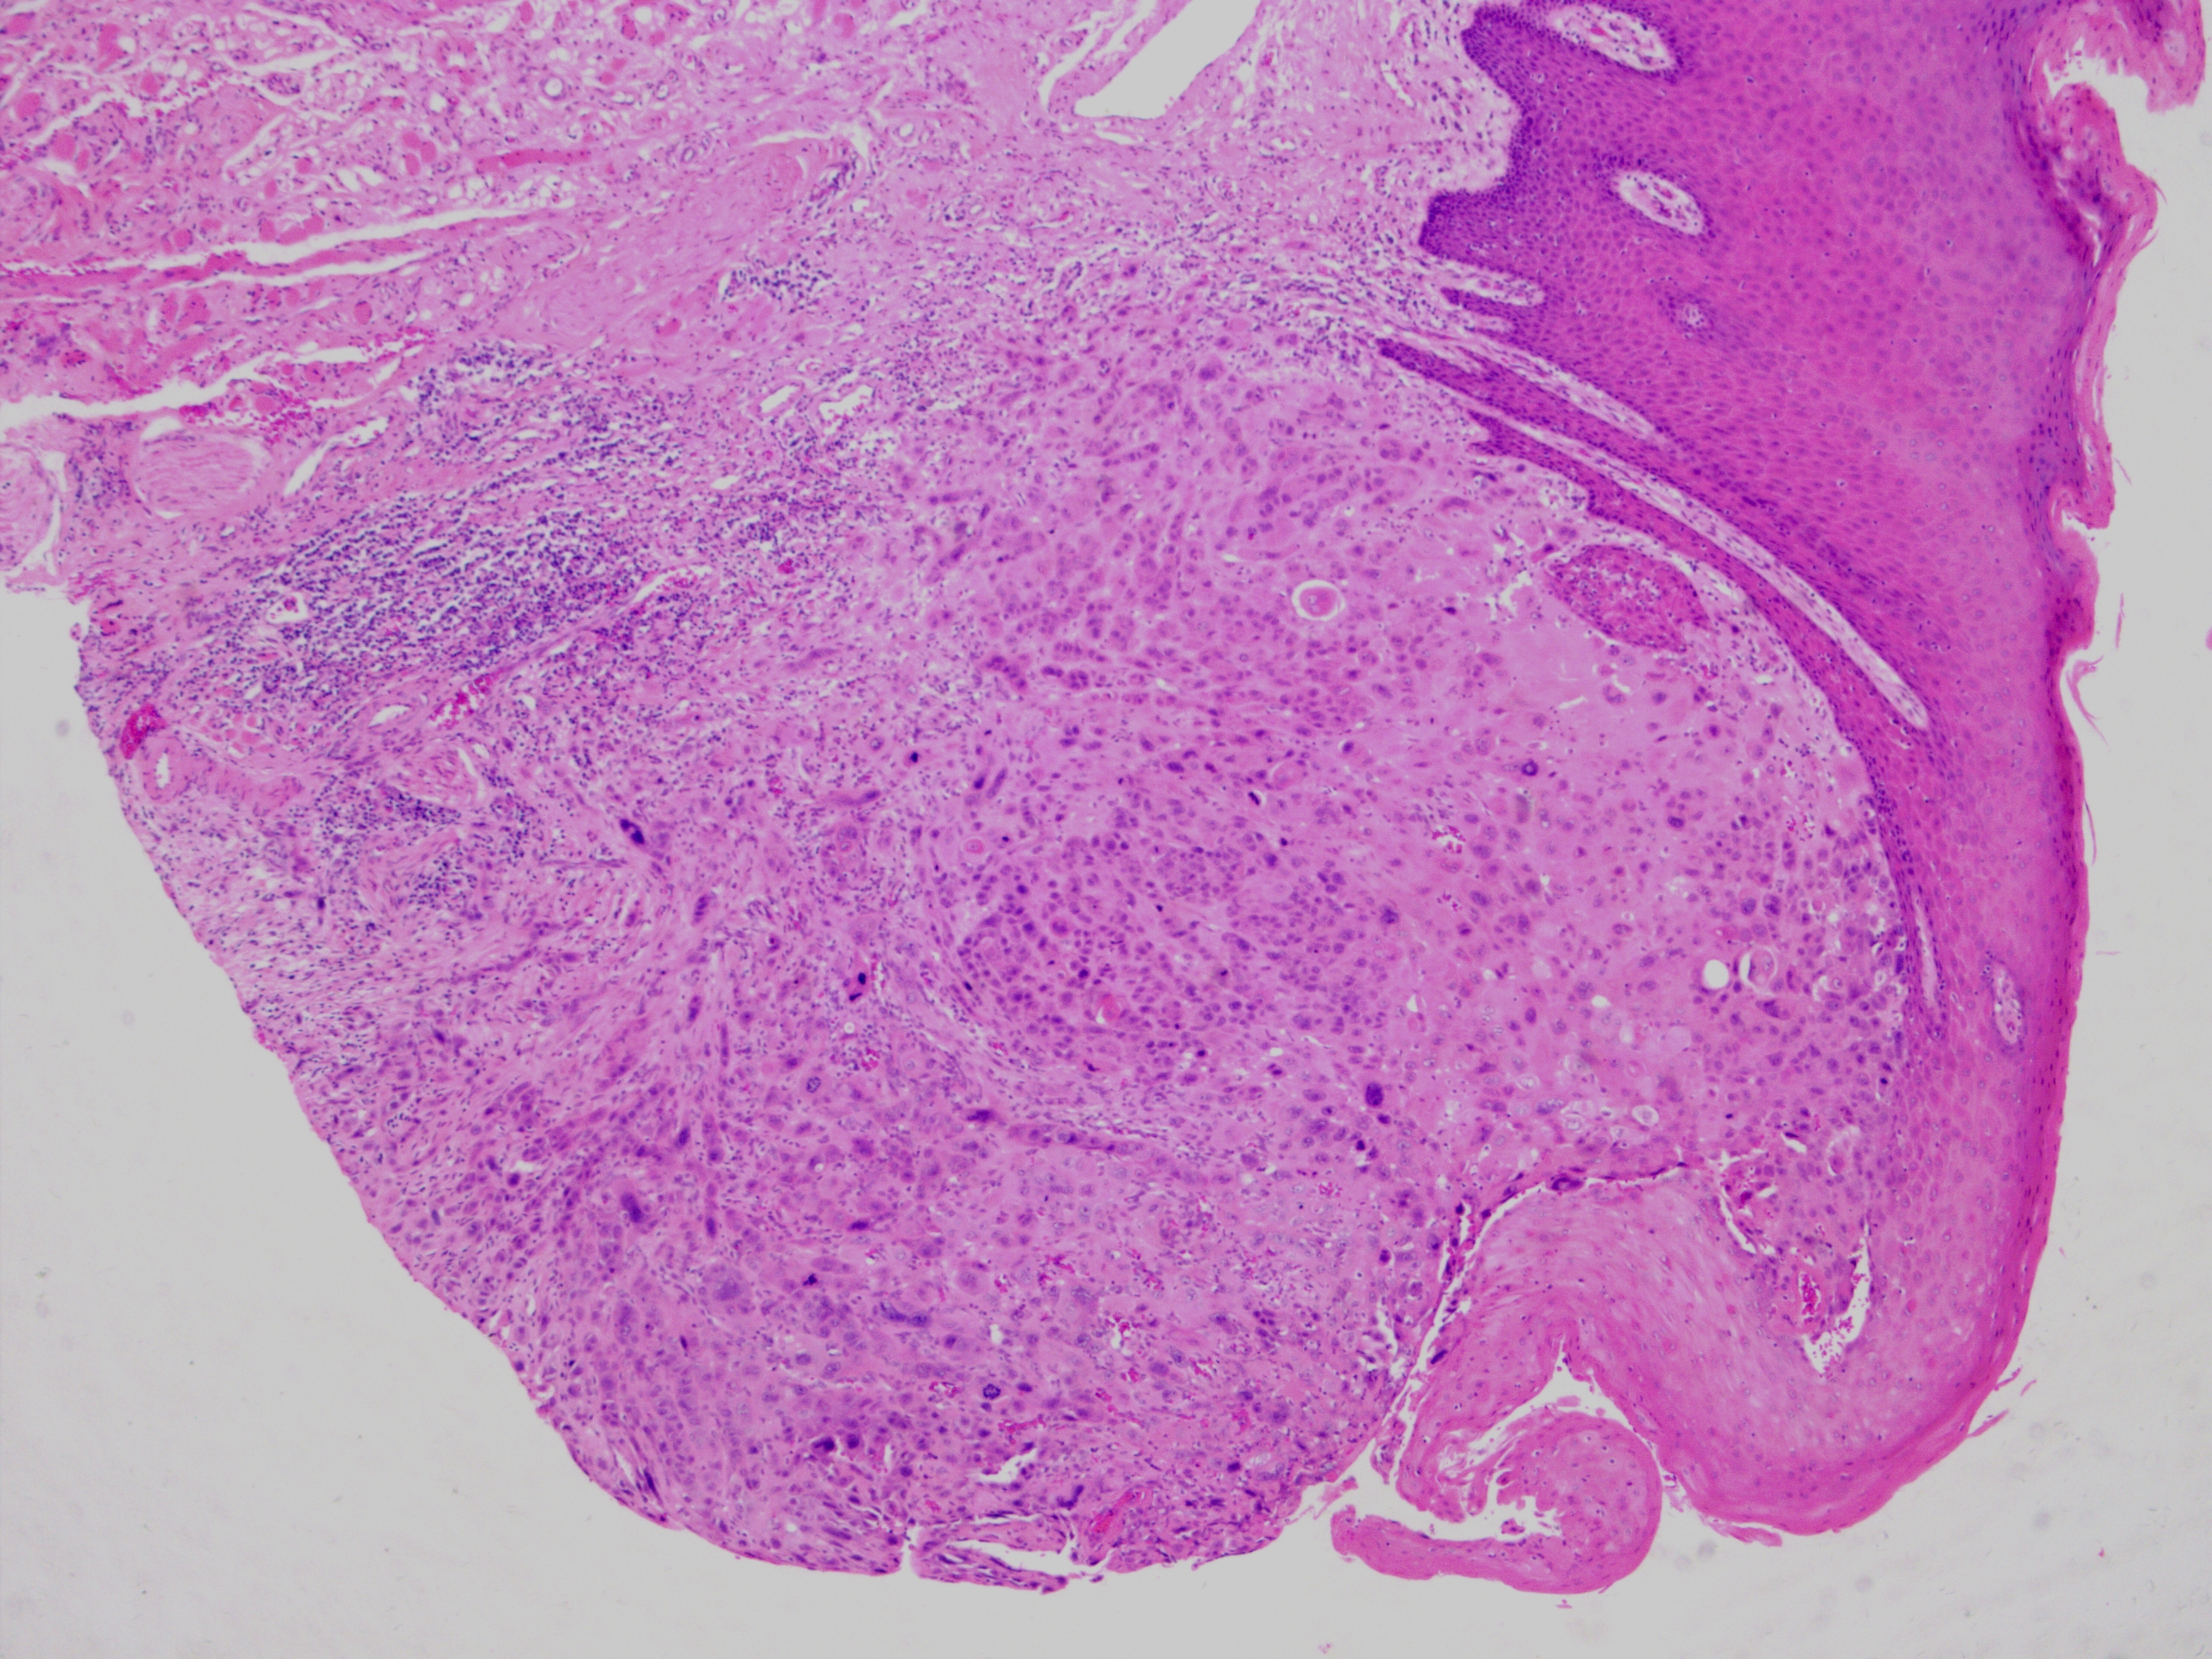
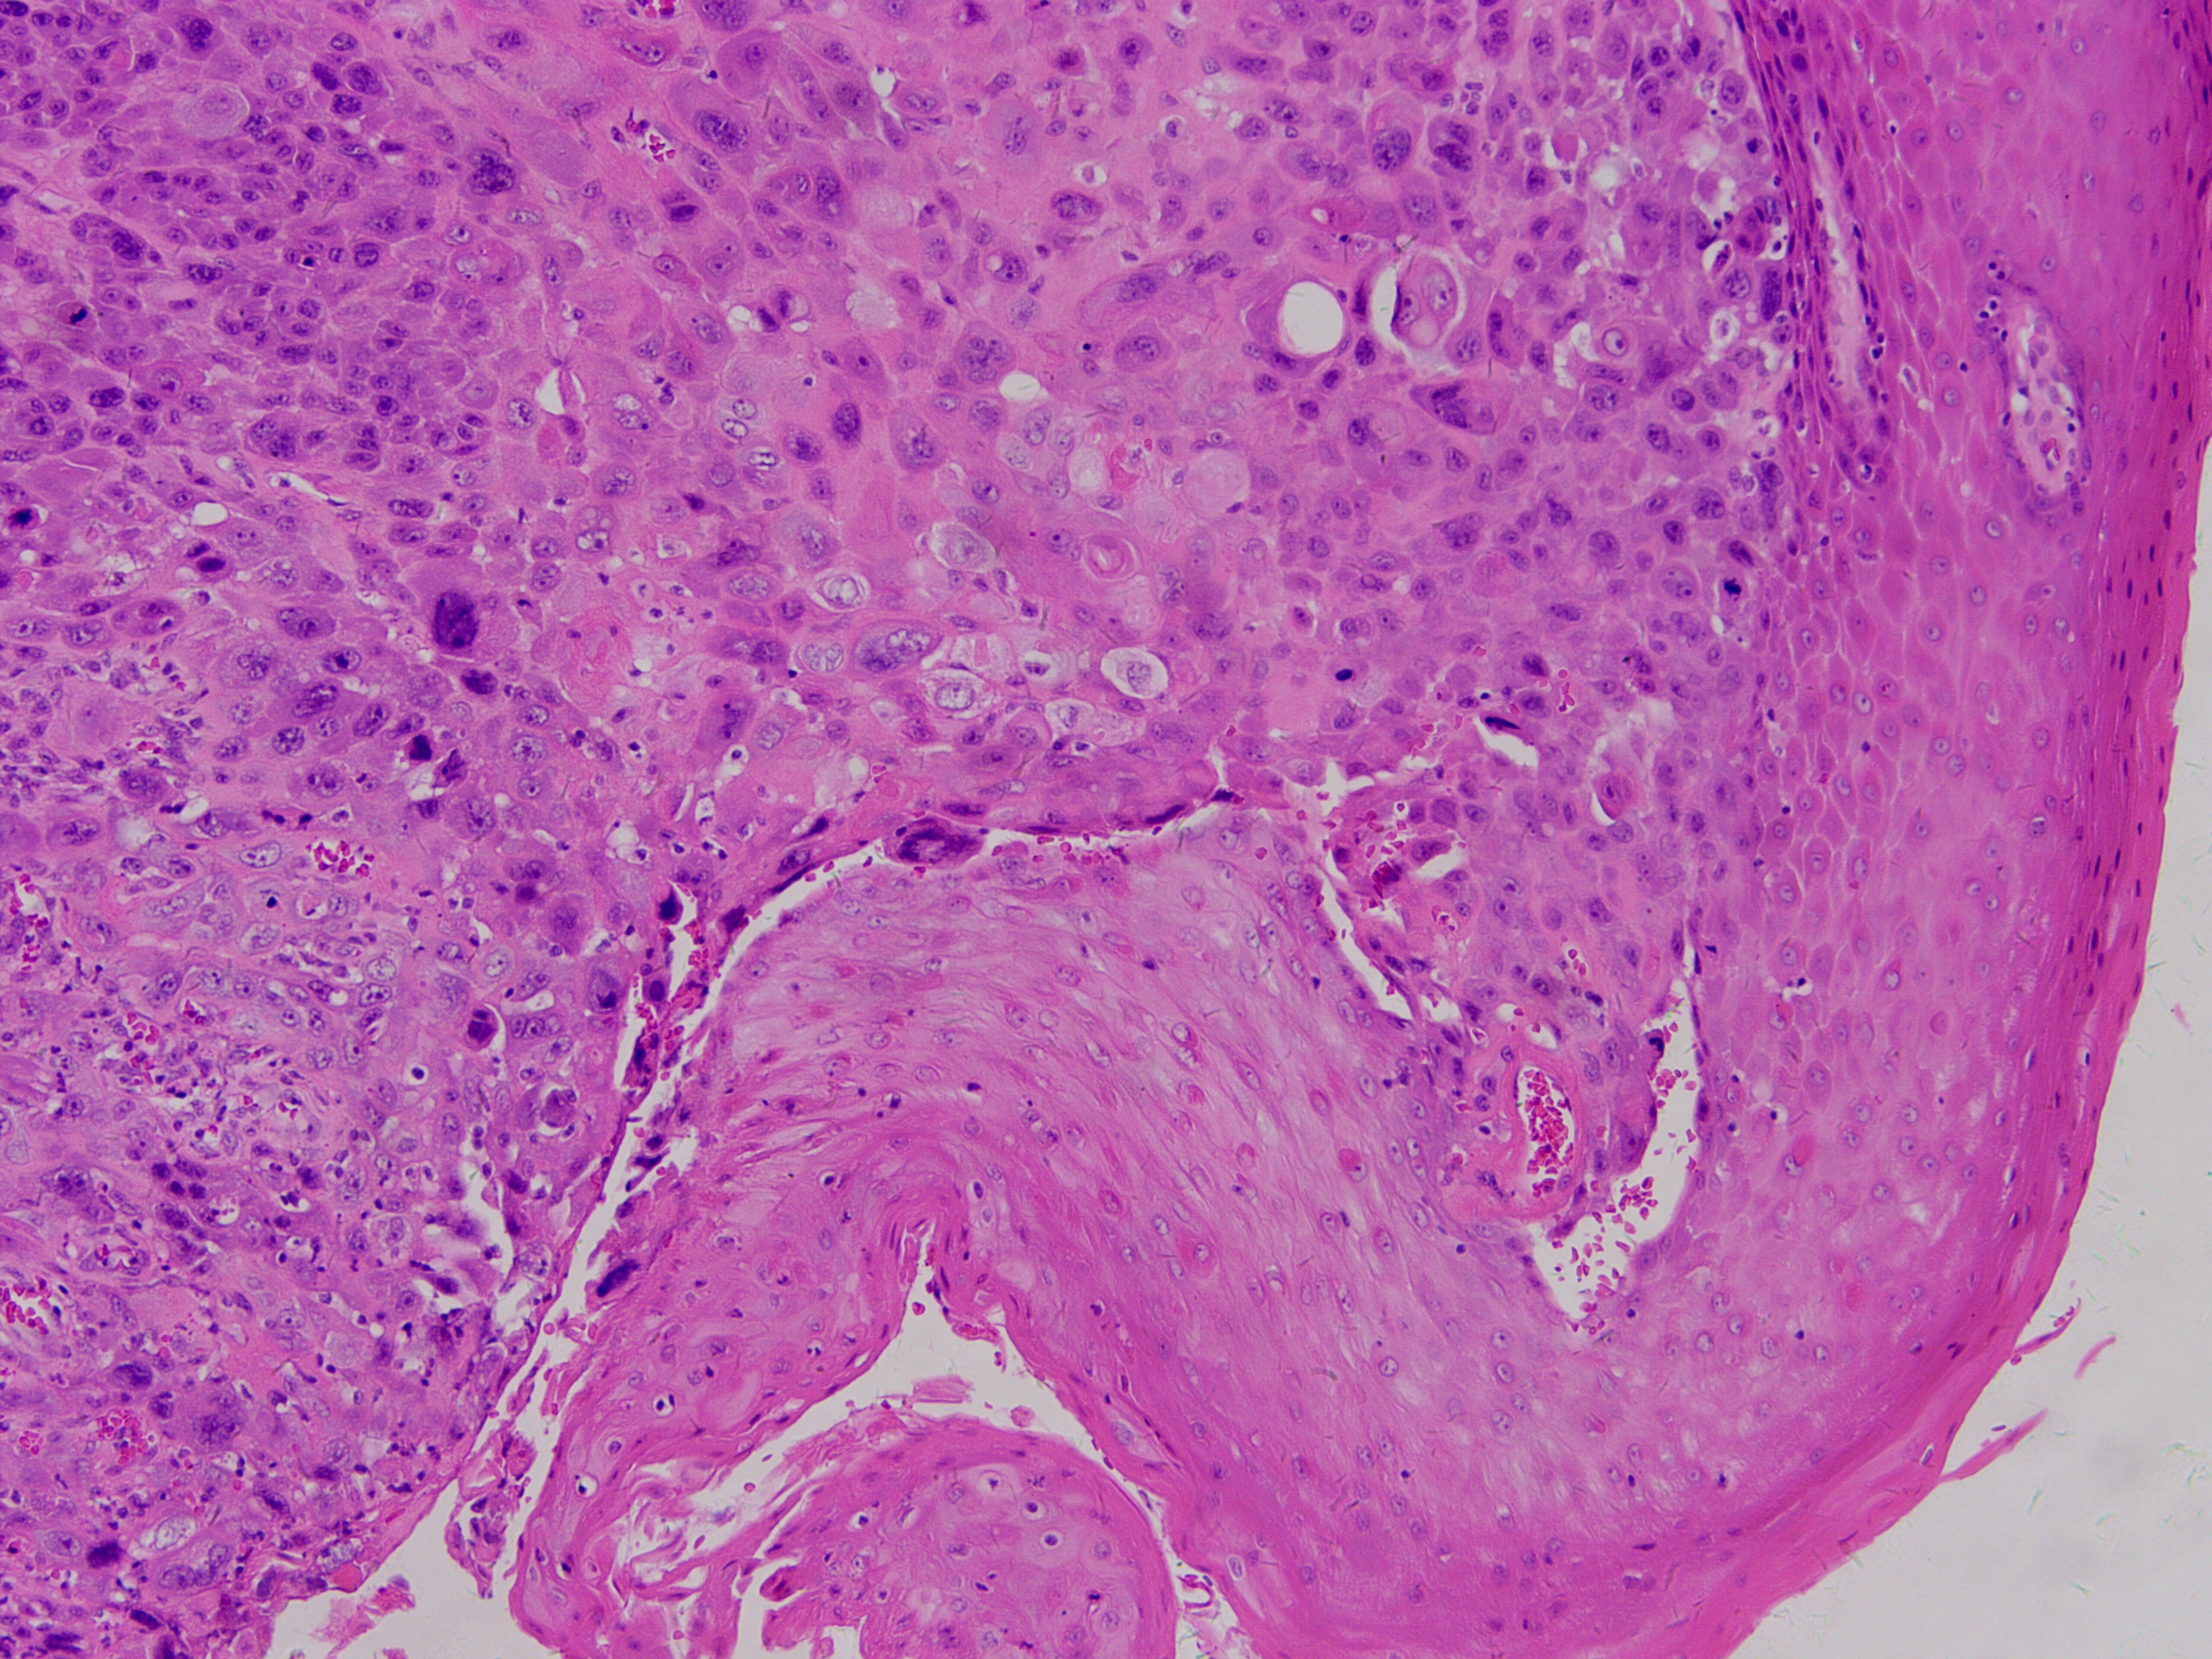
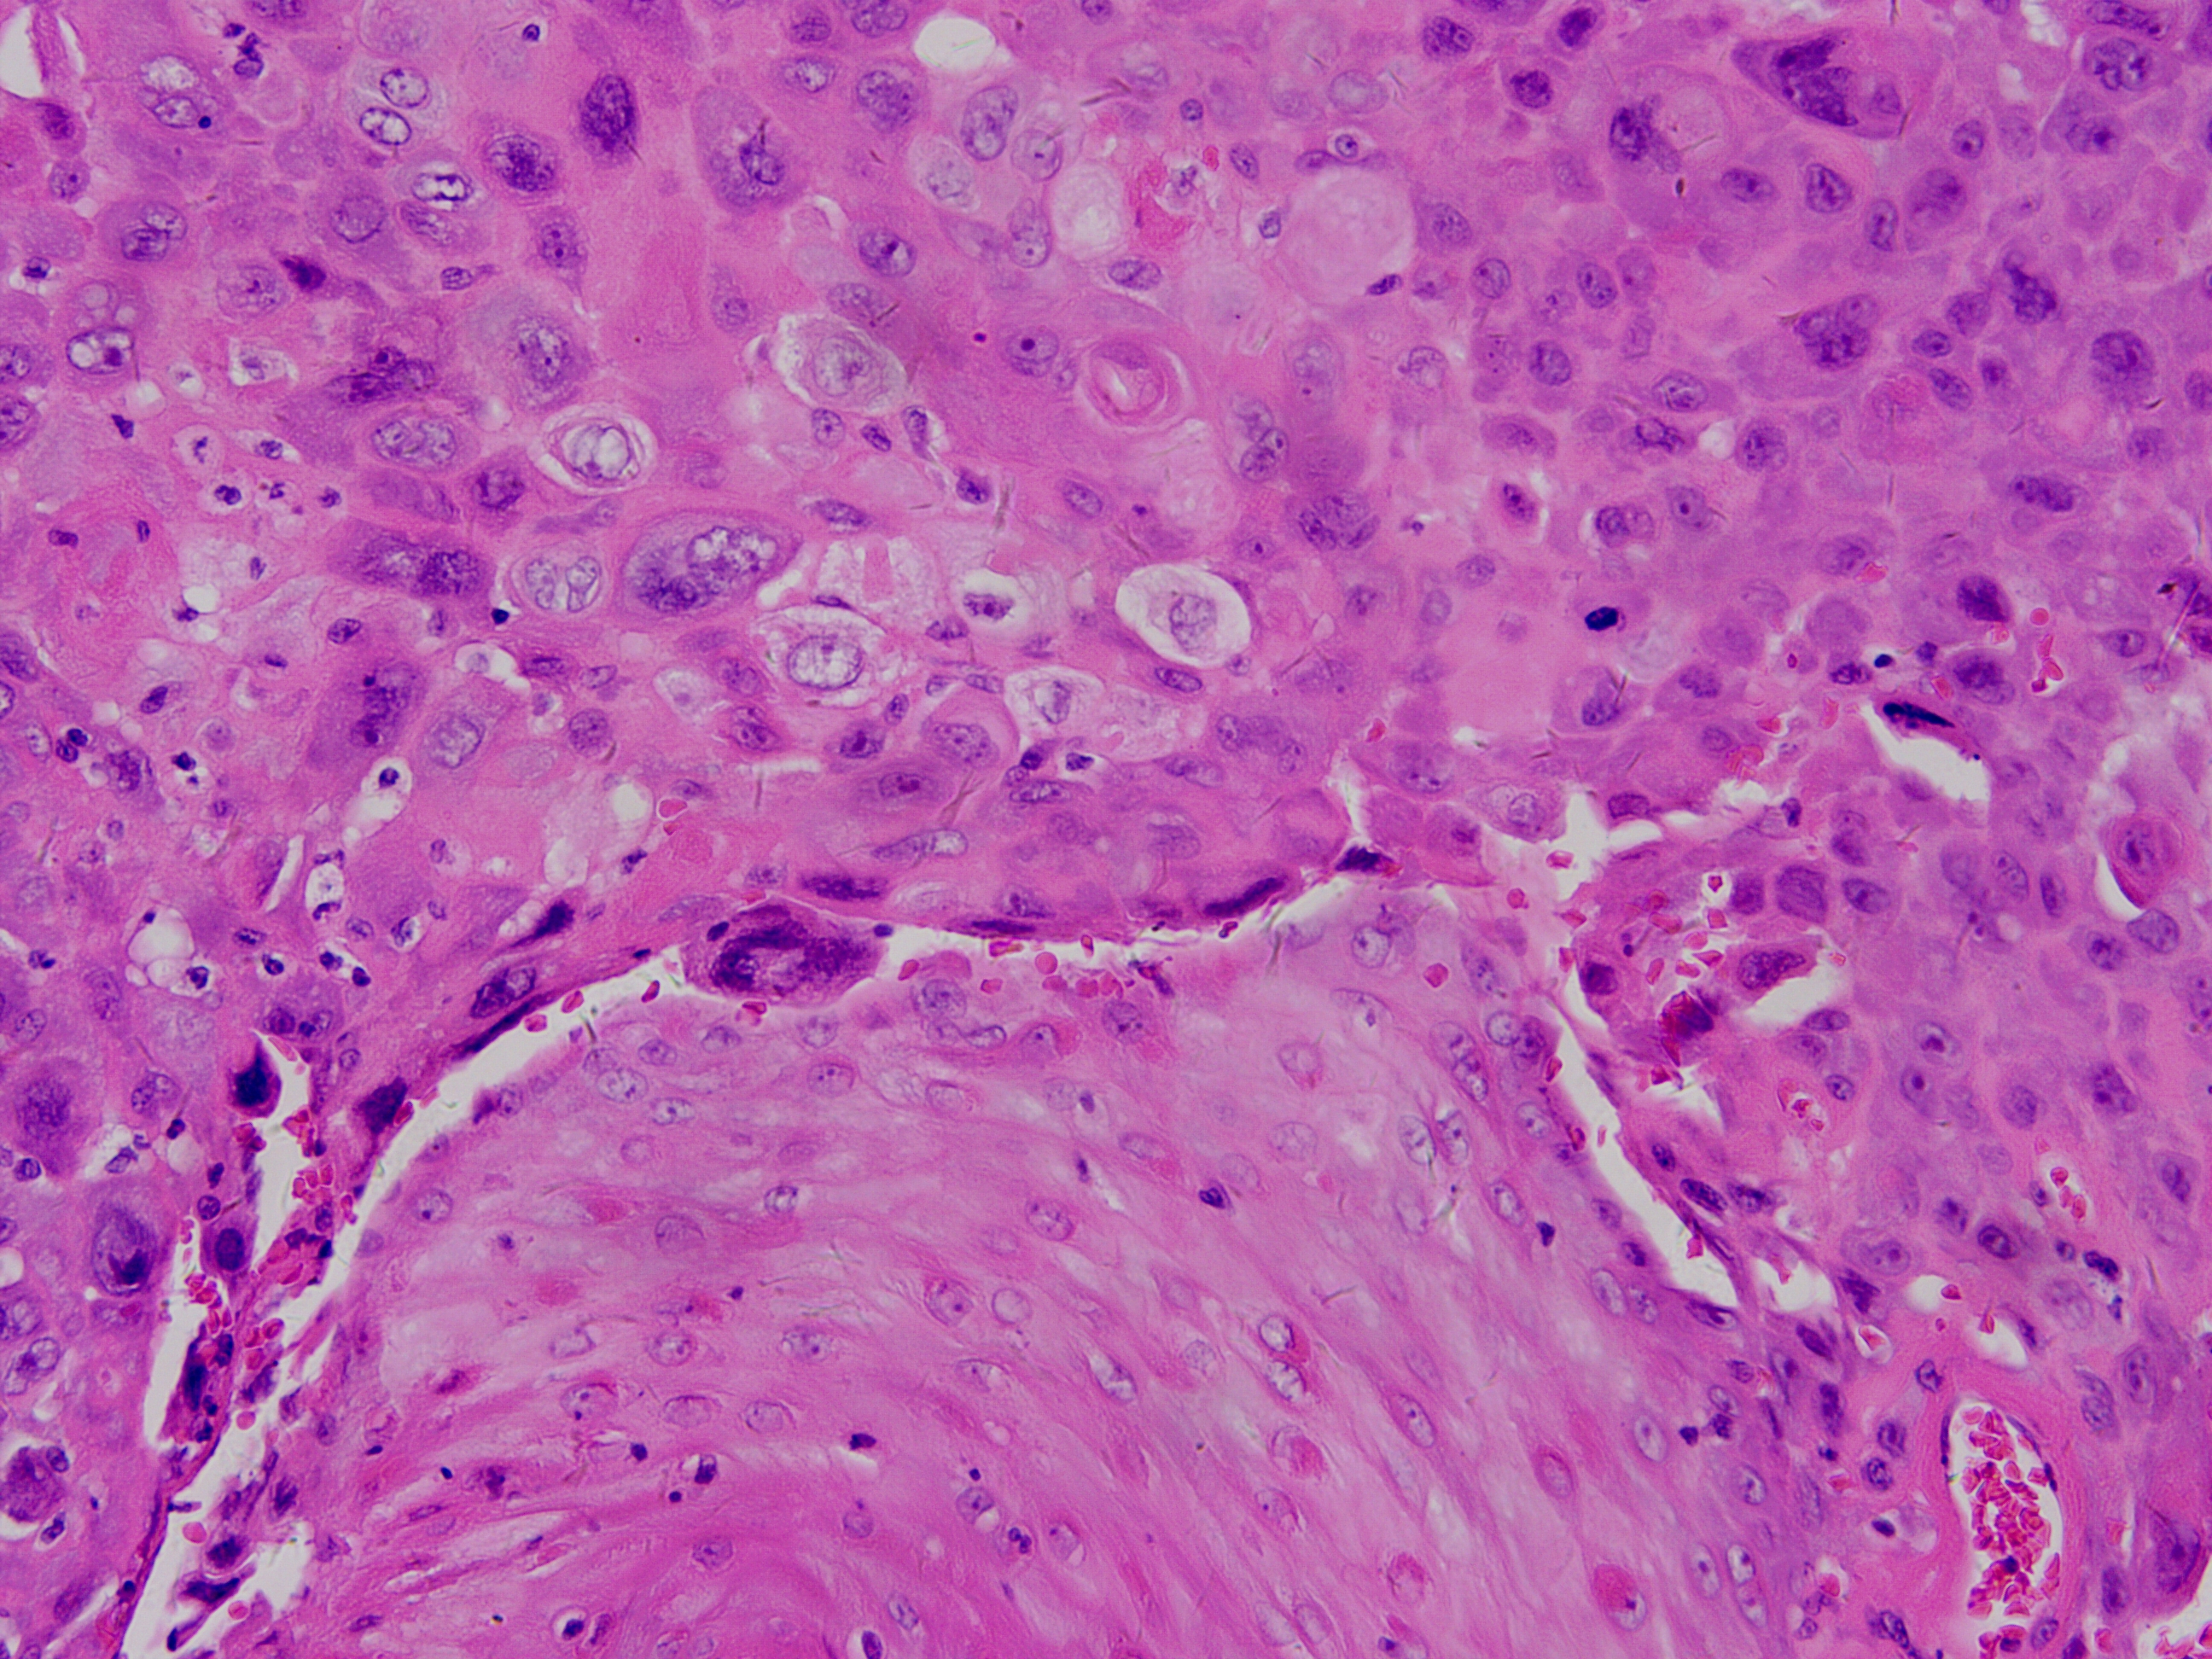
H&E-stained tissue from a patient who had surgery for a lesion of the tongue. The photos show the tumor with objectives of 4×, 10× and 20×, in that order.
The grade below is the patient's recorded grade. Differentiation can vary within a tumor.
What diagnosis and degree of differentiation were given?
Oral squamous cell carcinoma, moderately differentiated.